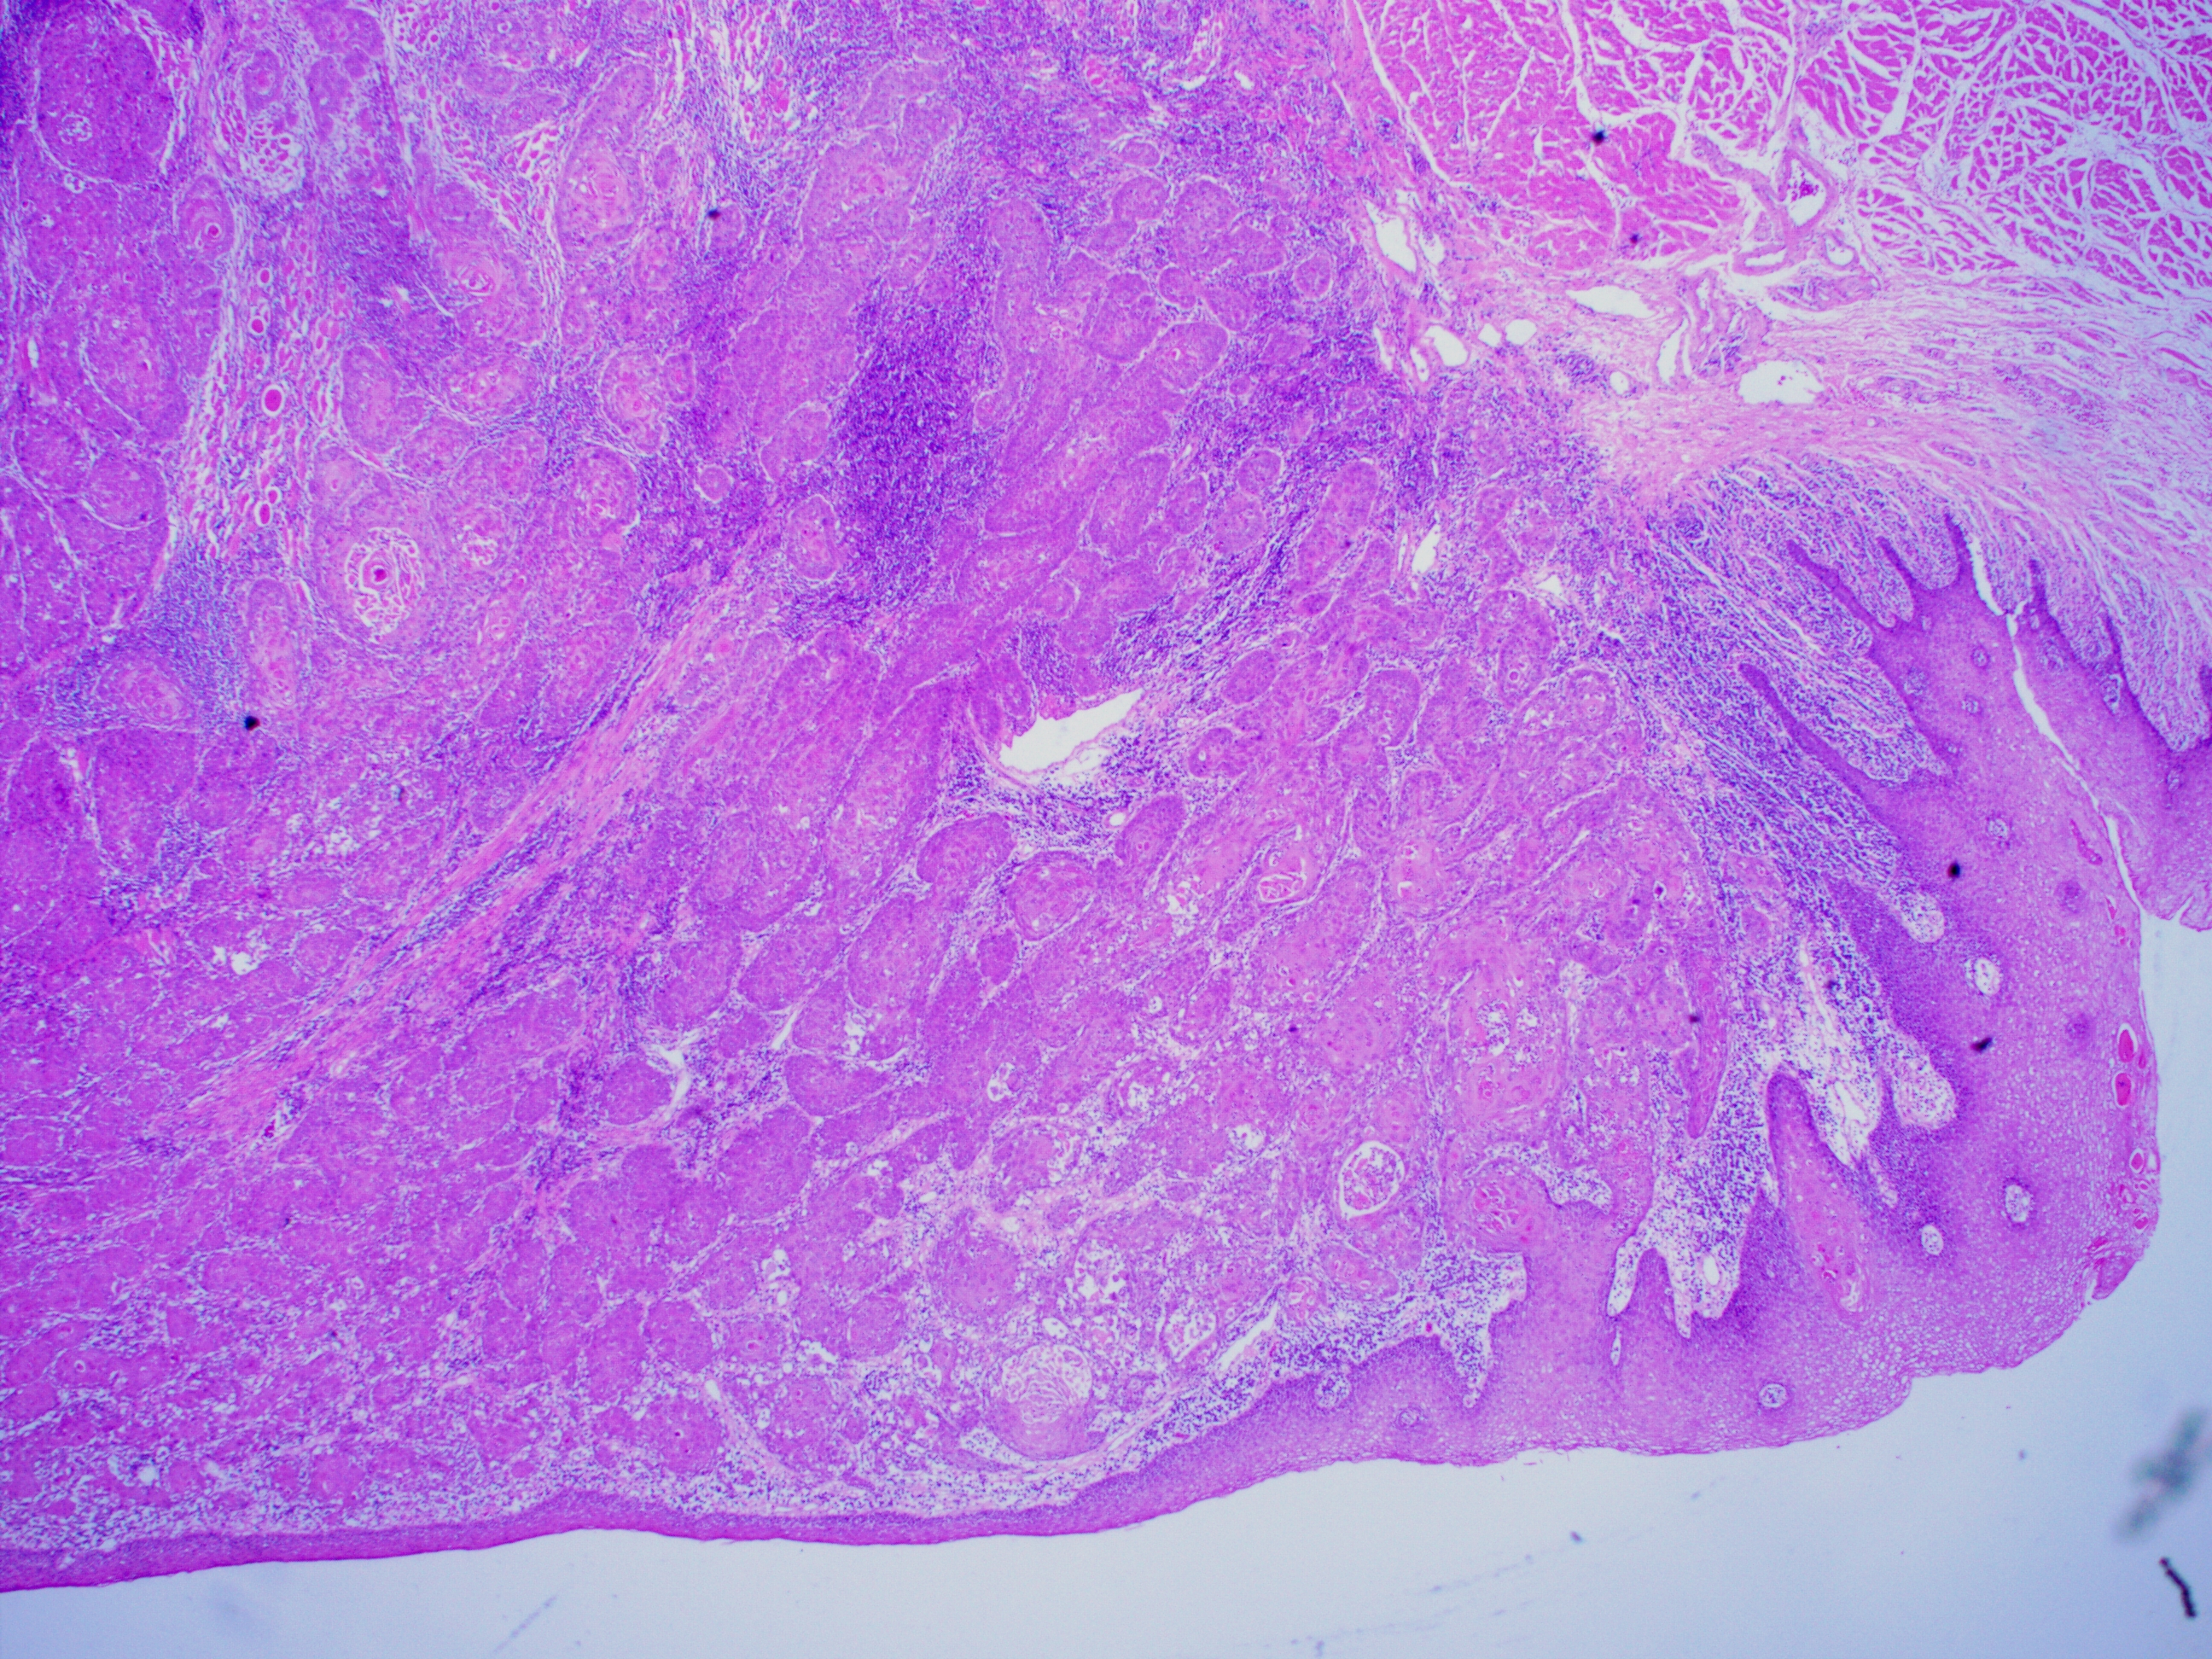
Figure 1. H&E, original magnification ×20.
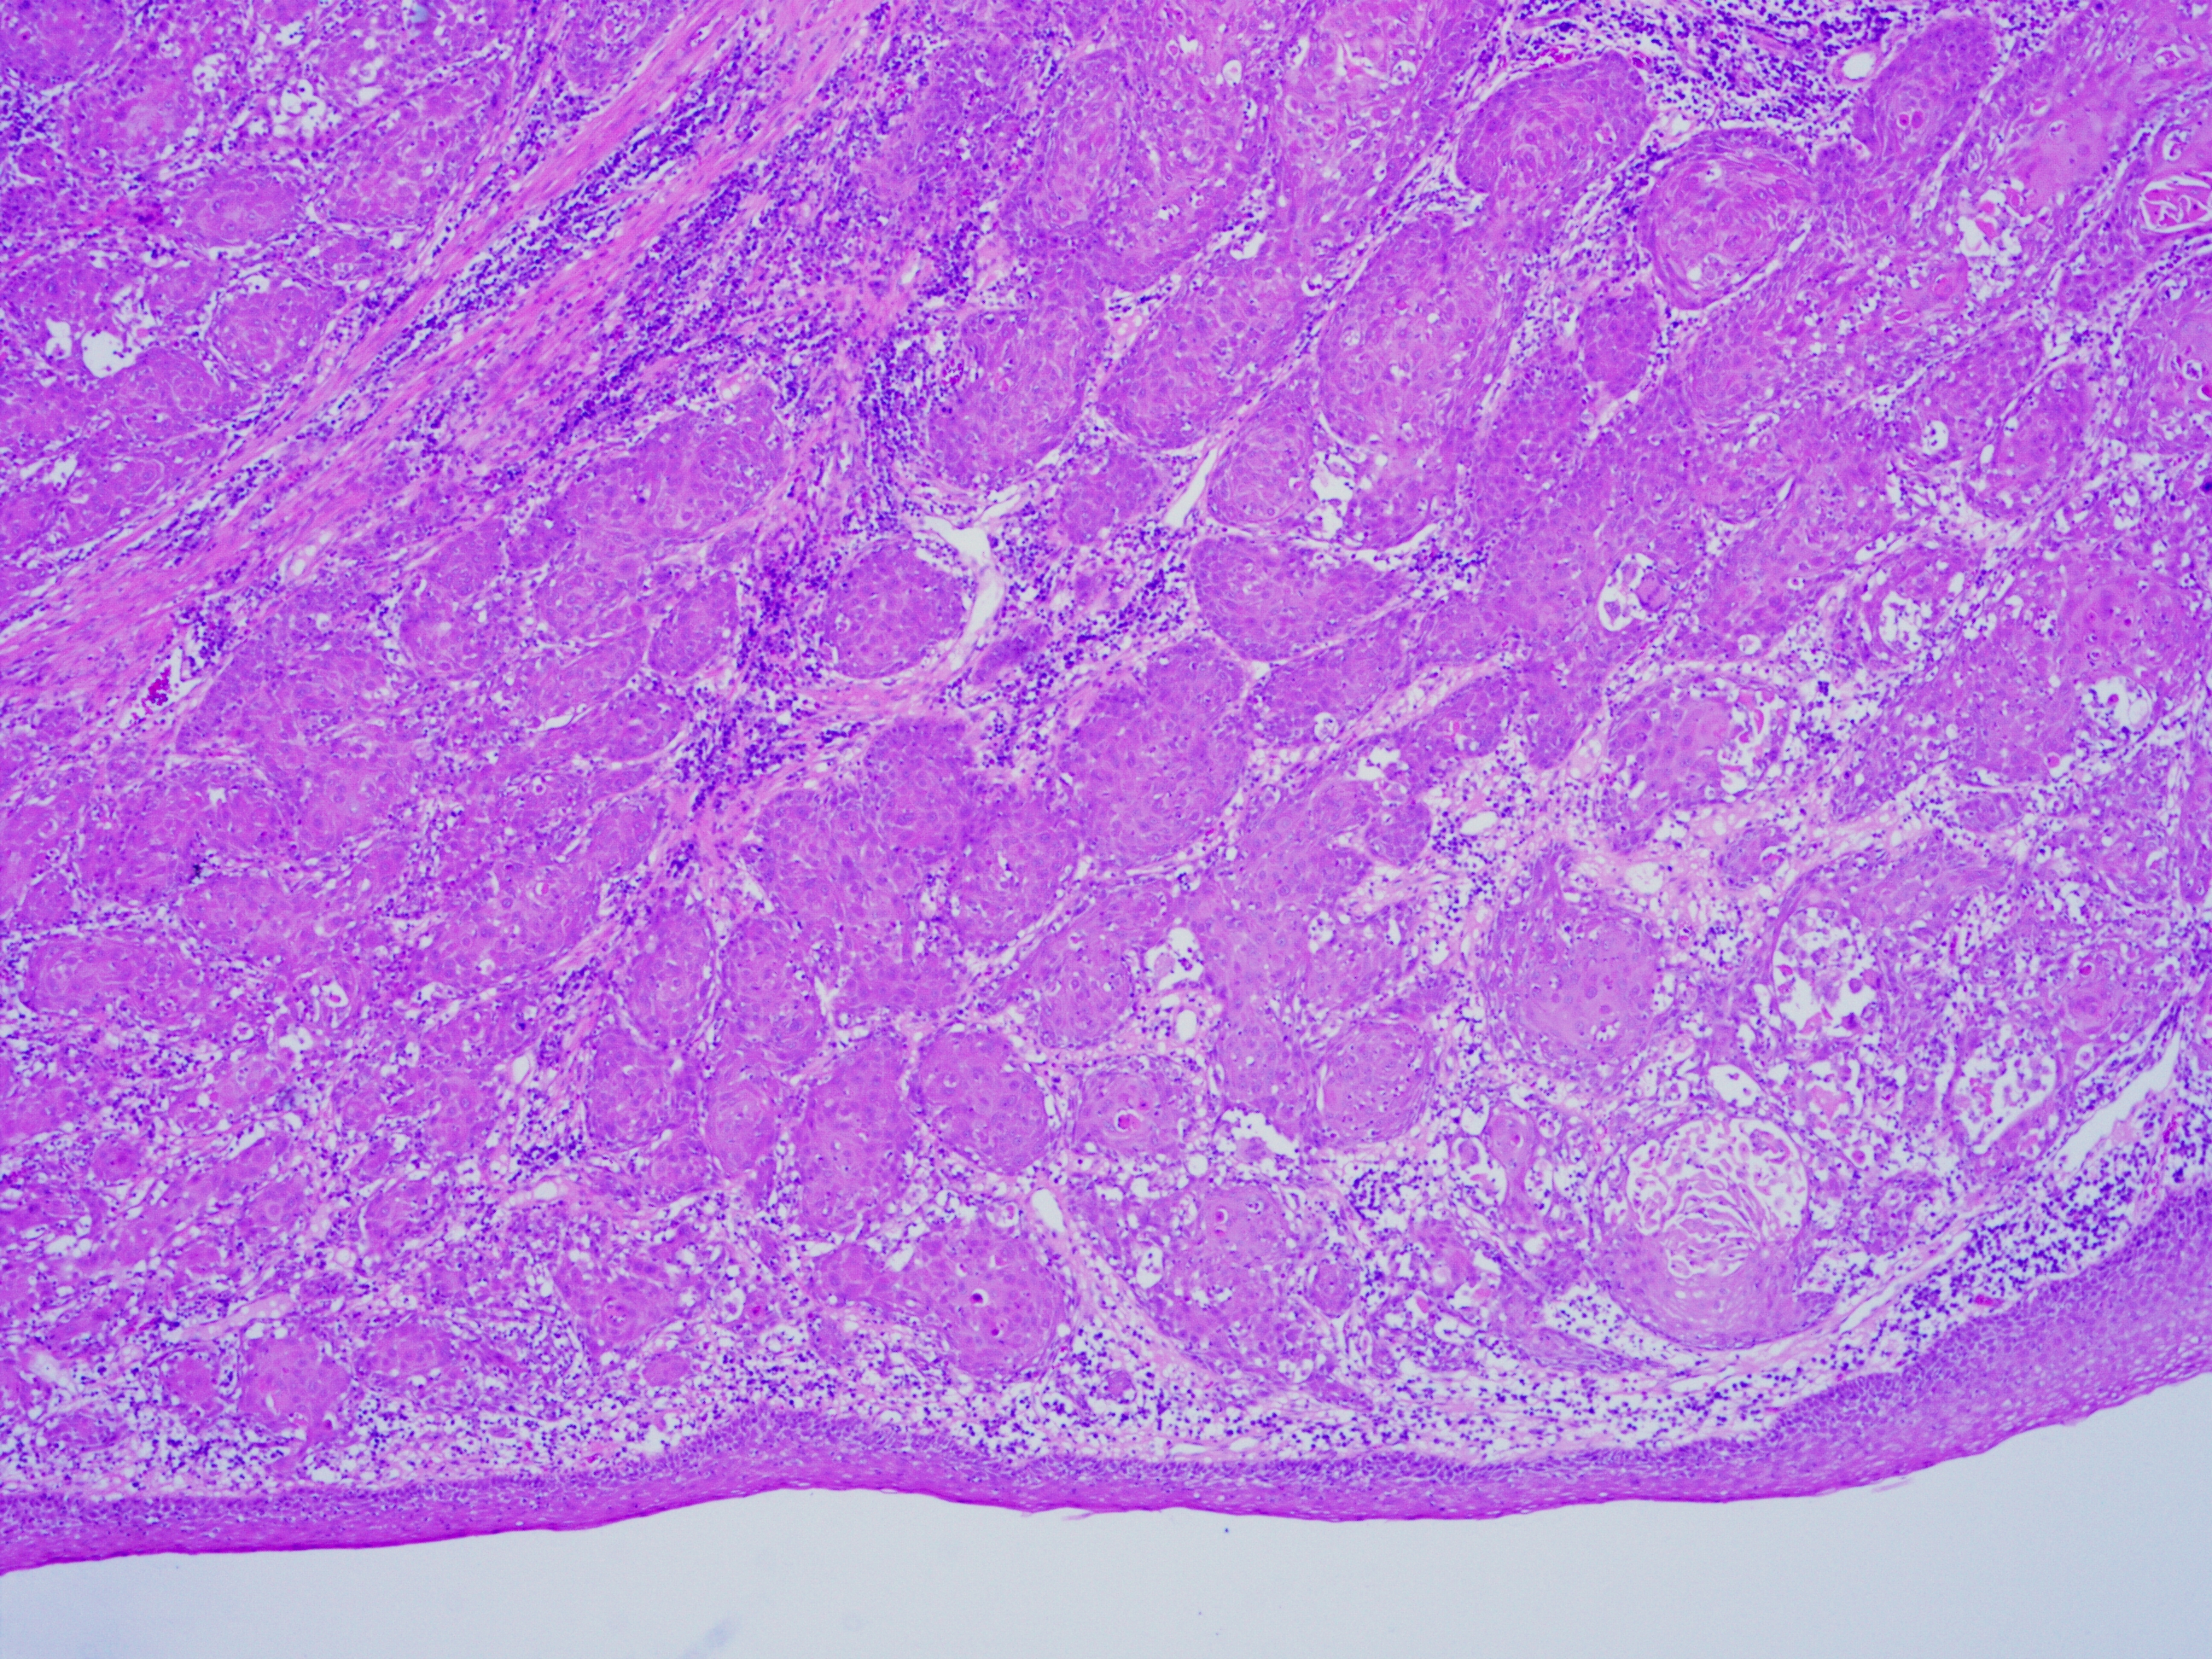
Figure 2. H&E, original magnification ×40.
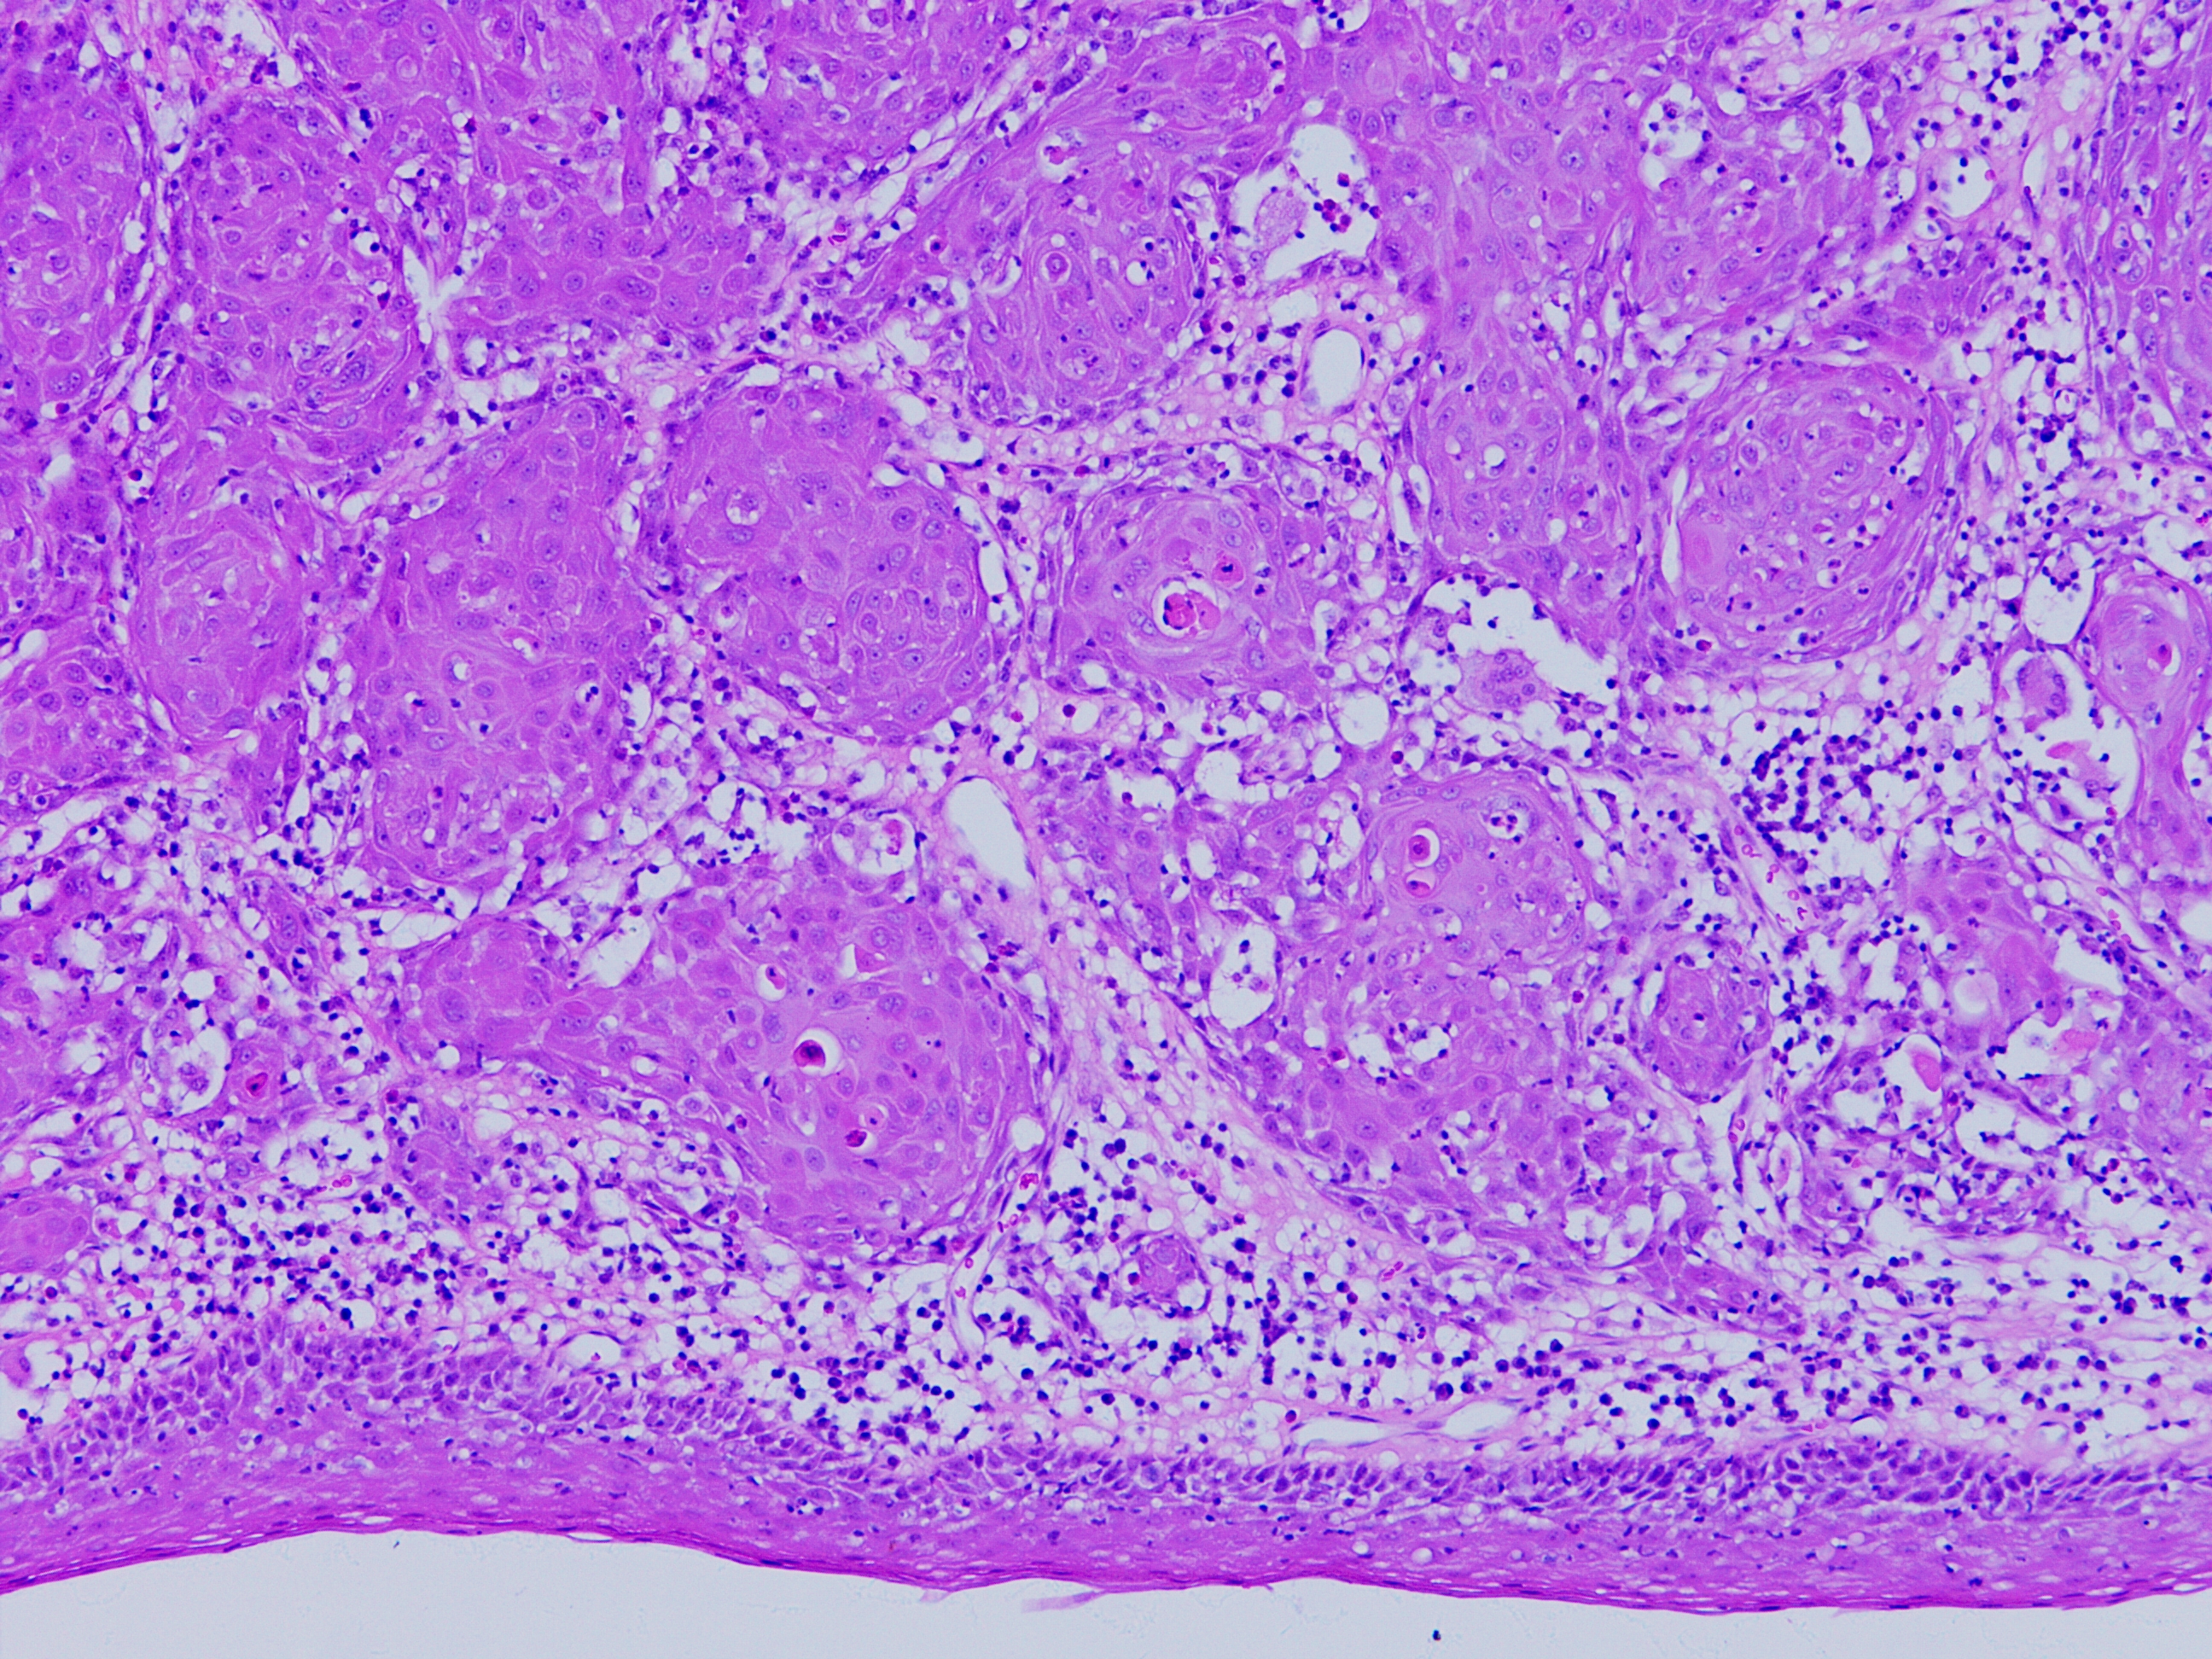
Figure 3. H&E, original magnification ×100.
Light microscopy, hematoxylin and eosin stain, tissue from the tongue. In view is the lesion.
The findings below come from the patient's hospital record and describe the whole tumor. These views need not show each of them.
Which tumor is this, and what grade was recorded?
Well differentiated squamous cell carcinoma of the tongue.
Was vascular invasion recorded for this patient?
No.
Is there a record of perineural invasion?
No.
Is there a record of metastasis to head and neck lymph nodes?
No, none was recorded.
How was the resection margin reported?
Negative.